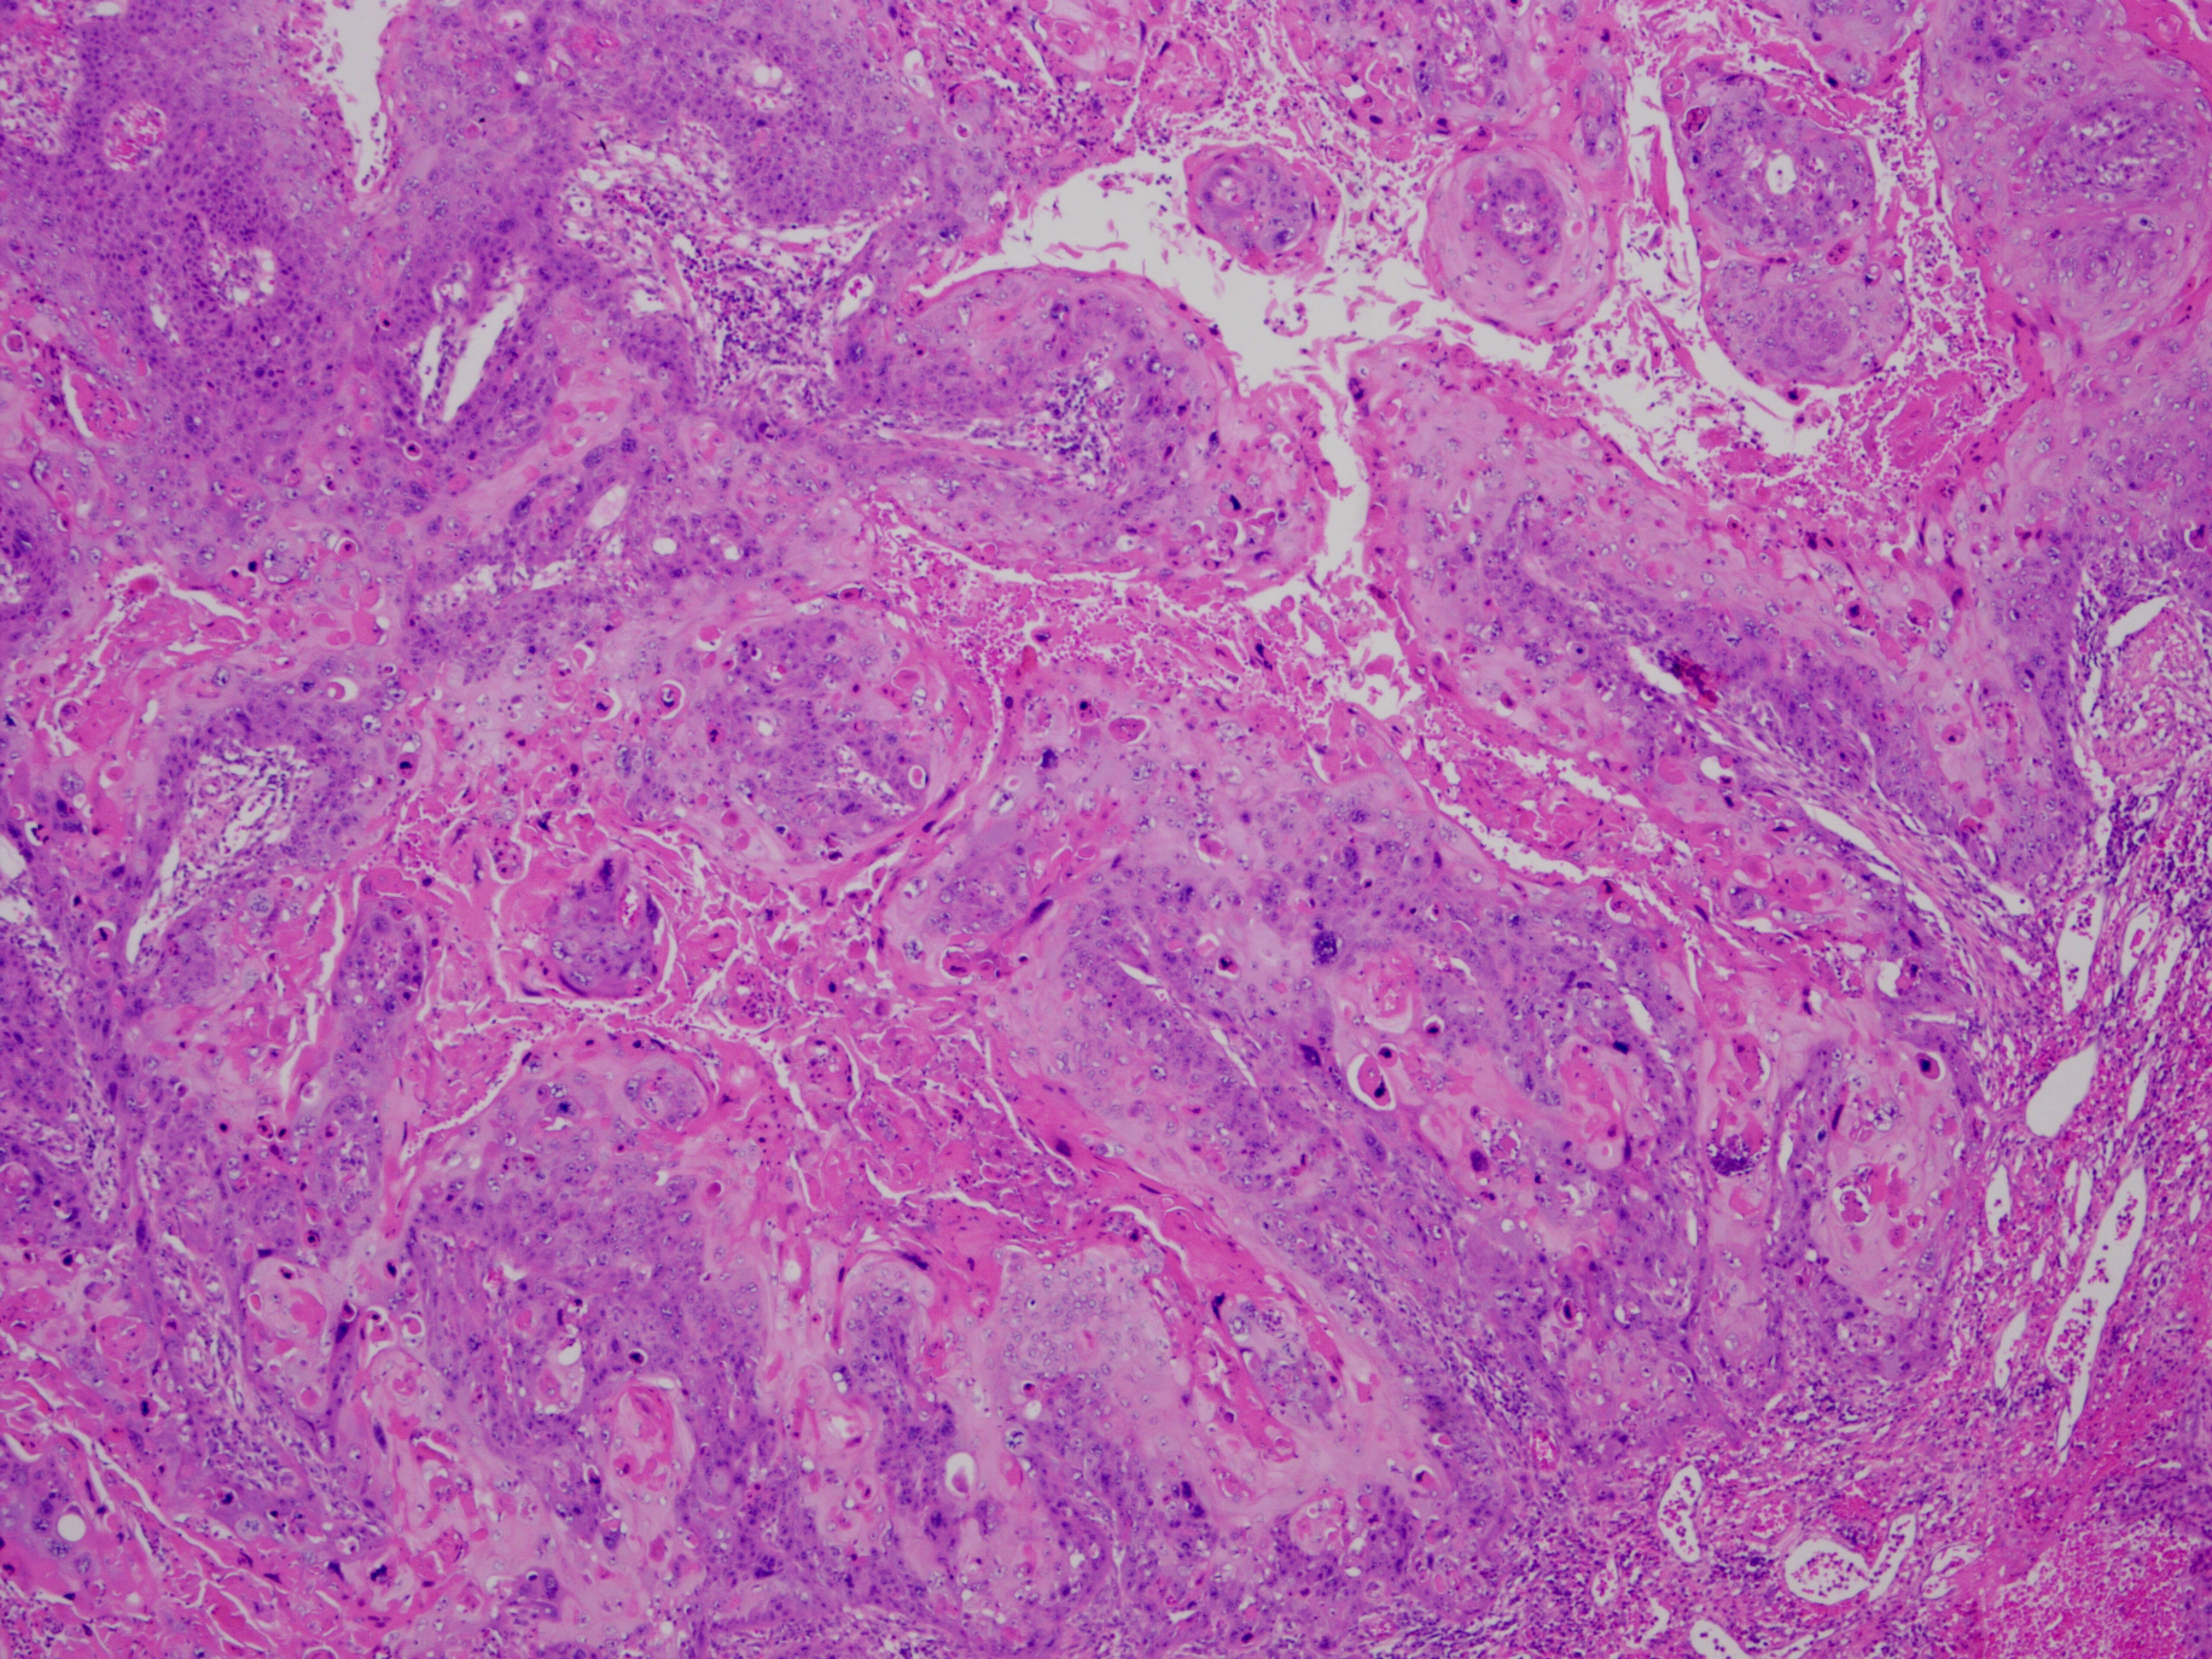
Image 1: H&E stain, original magnification ×40.
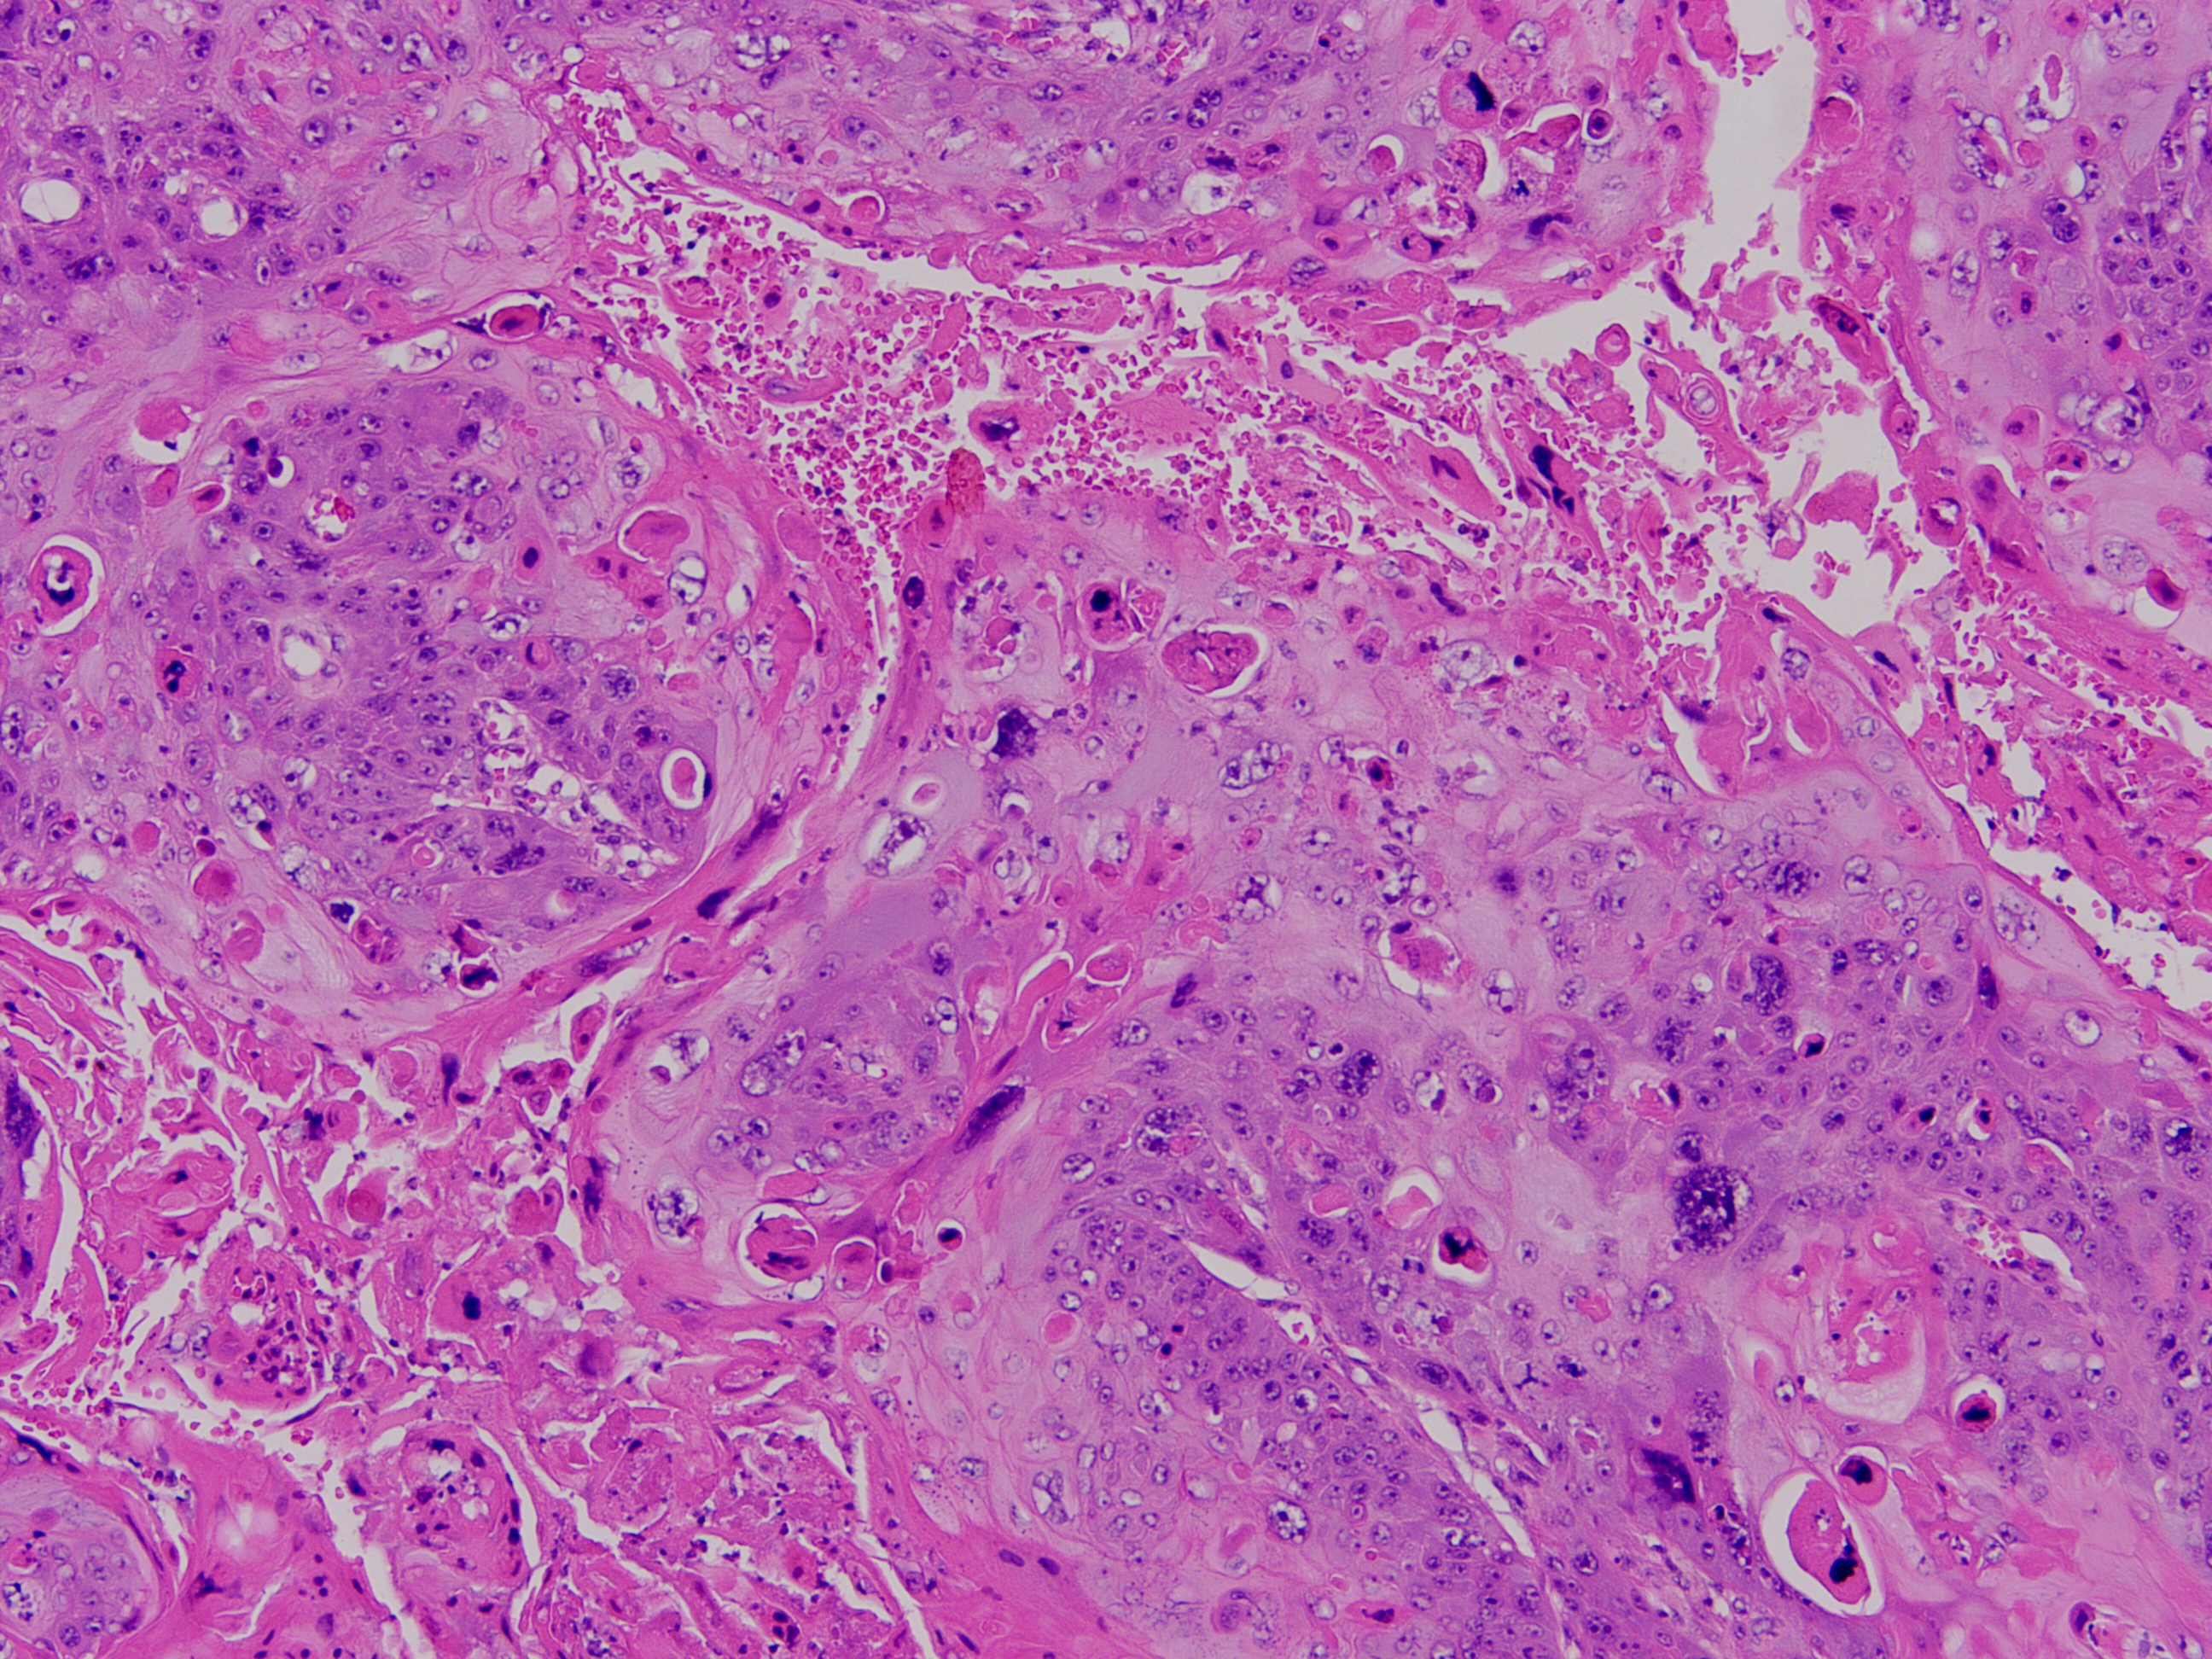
Image 2: H&E stain, original magnification ×100.
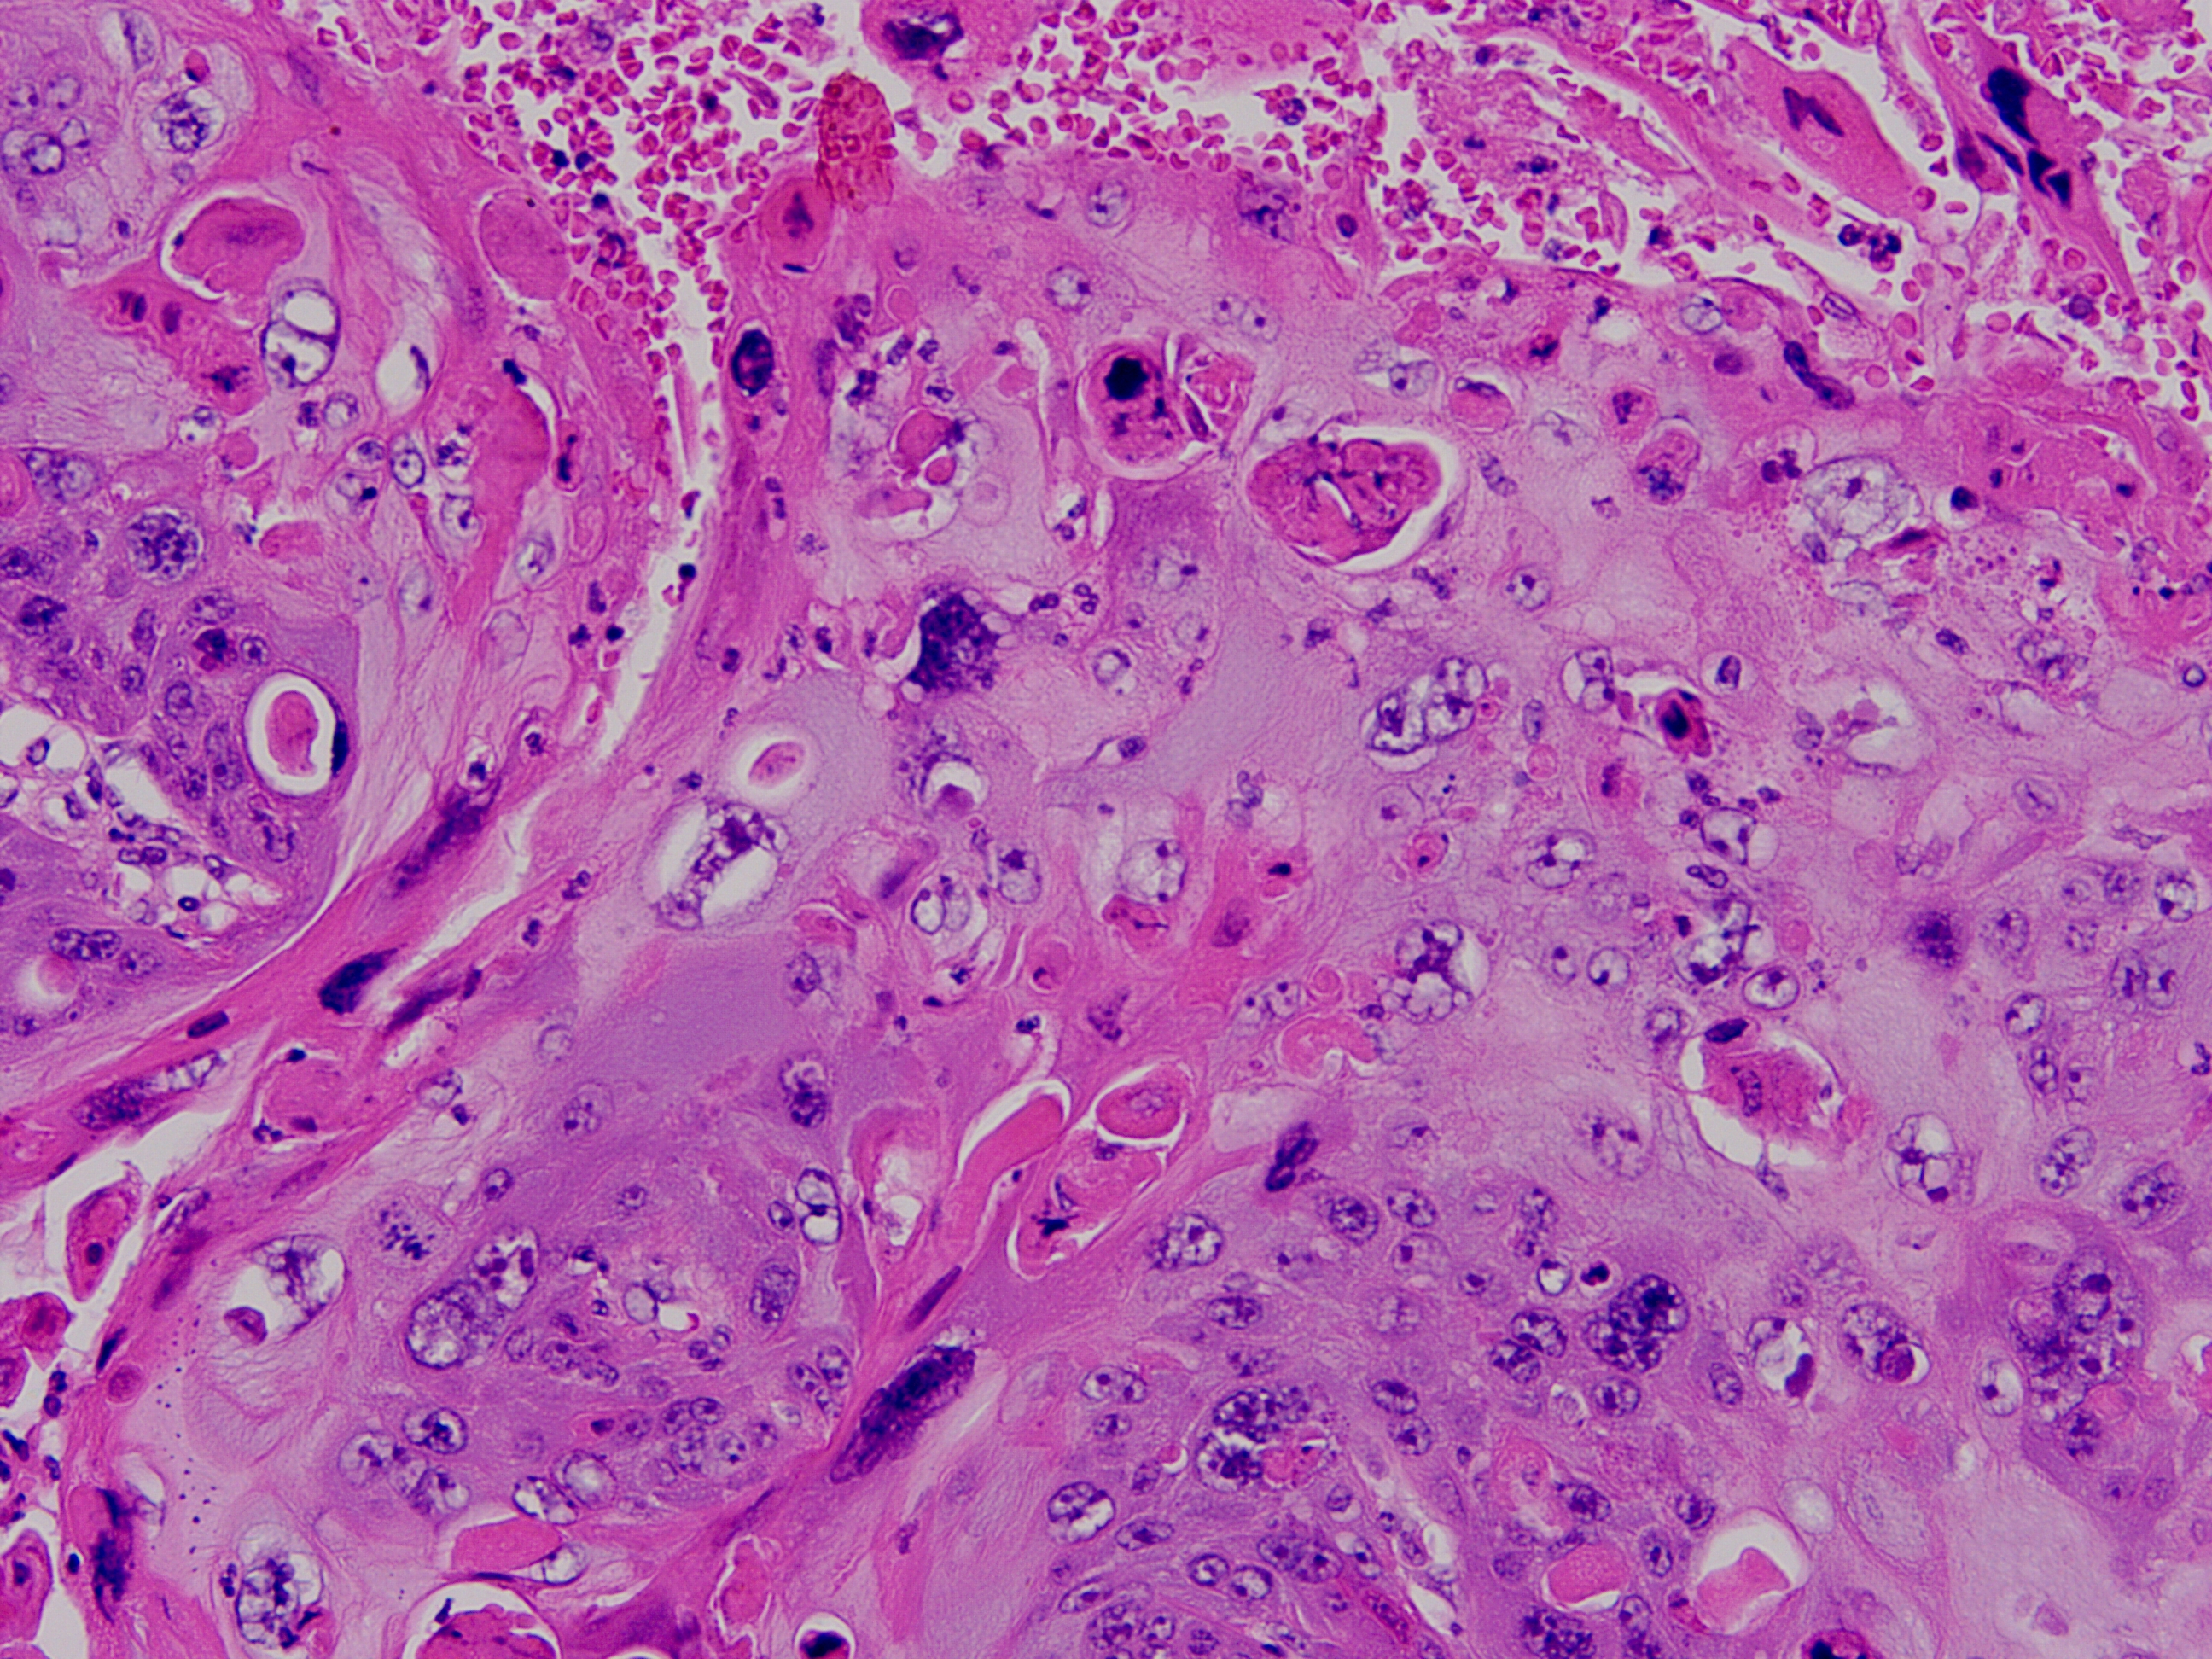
Image 3: H&E stain, original magnification ×200.
Hematoxylin and eosin section from the oropharynx or palate, with the tumor core photographed through the microscope.
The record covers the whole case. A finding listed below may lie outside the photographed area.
The diagnosis is moderately differentiated squamous cell carcinoma of the oropharynx or palate. Recorded findings include intravascular tumor emboli. No evidence of perineural invasion (PNI) or regional lymph node metastasis is recorded. The surgical margin was recorded as negative.